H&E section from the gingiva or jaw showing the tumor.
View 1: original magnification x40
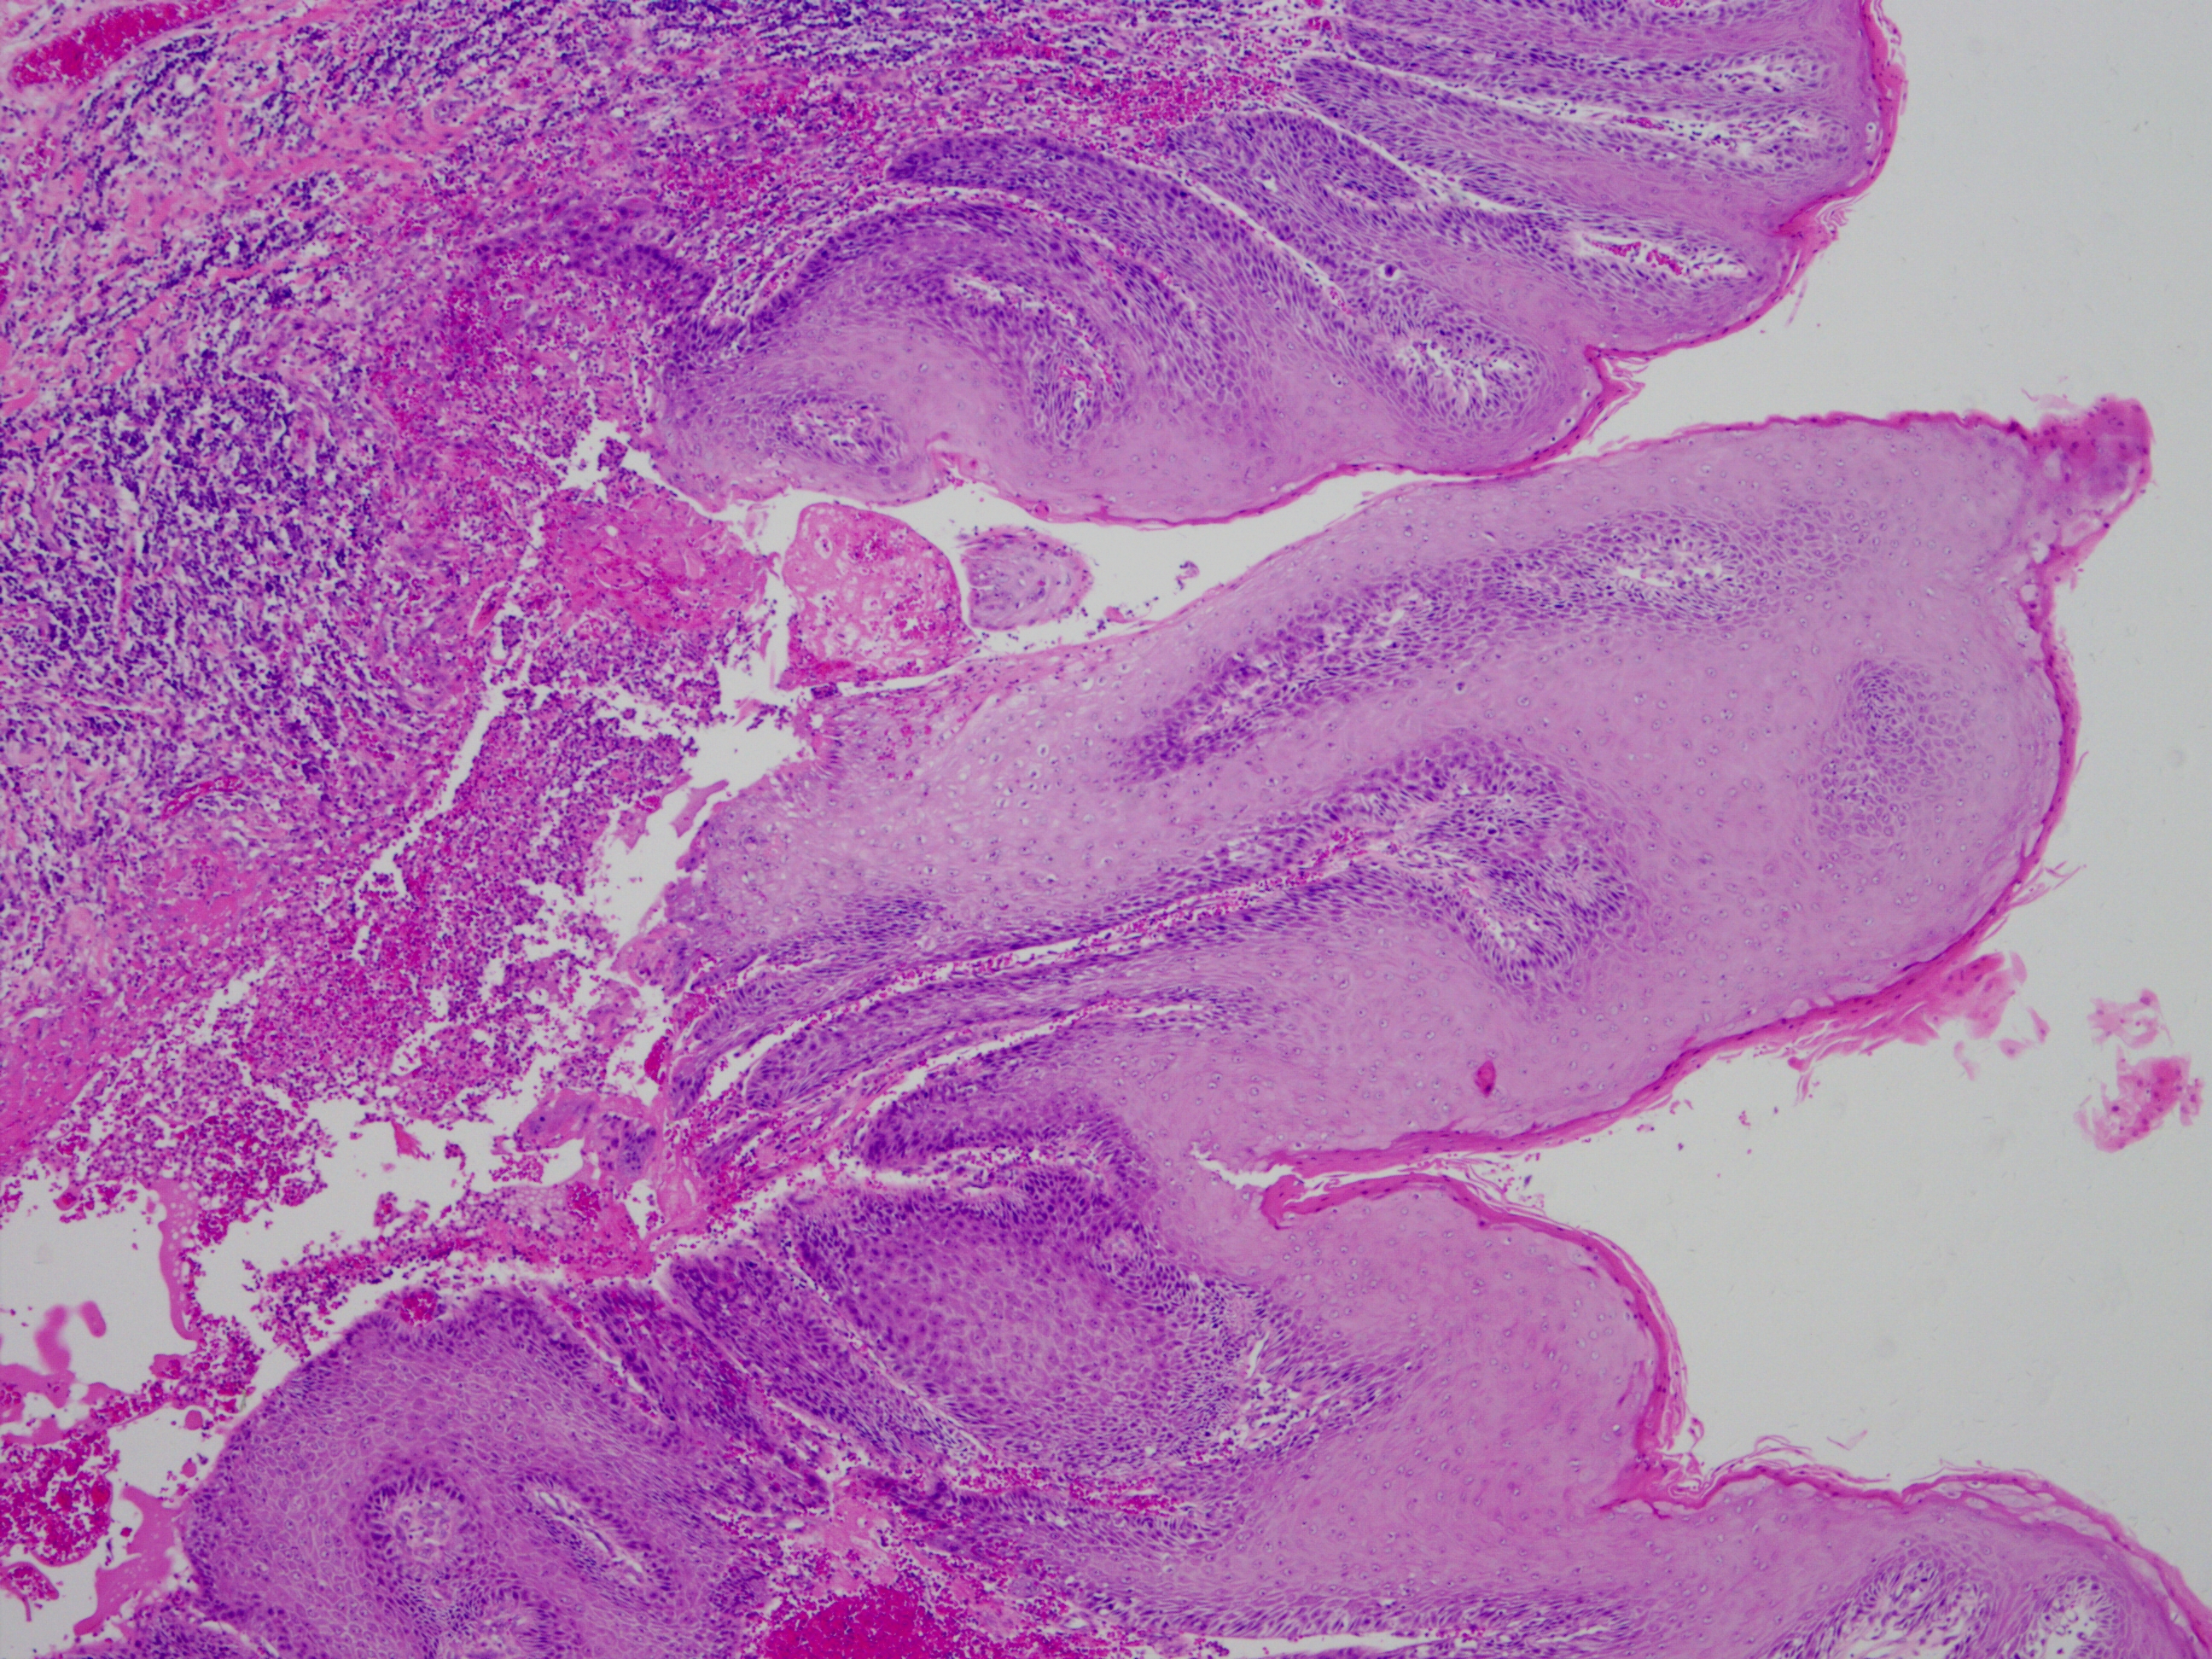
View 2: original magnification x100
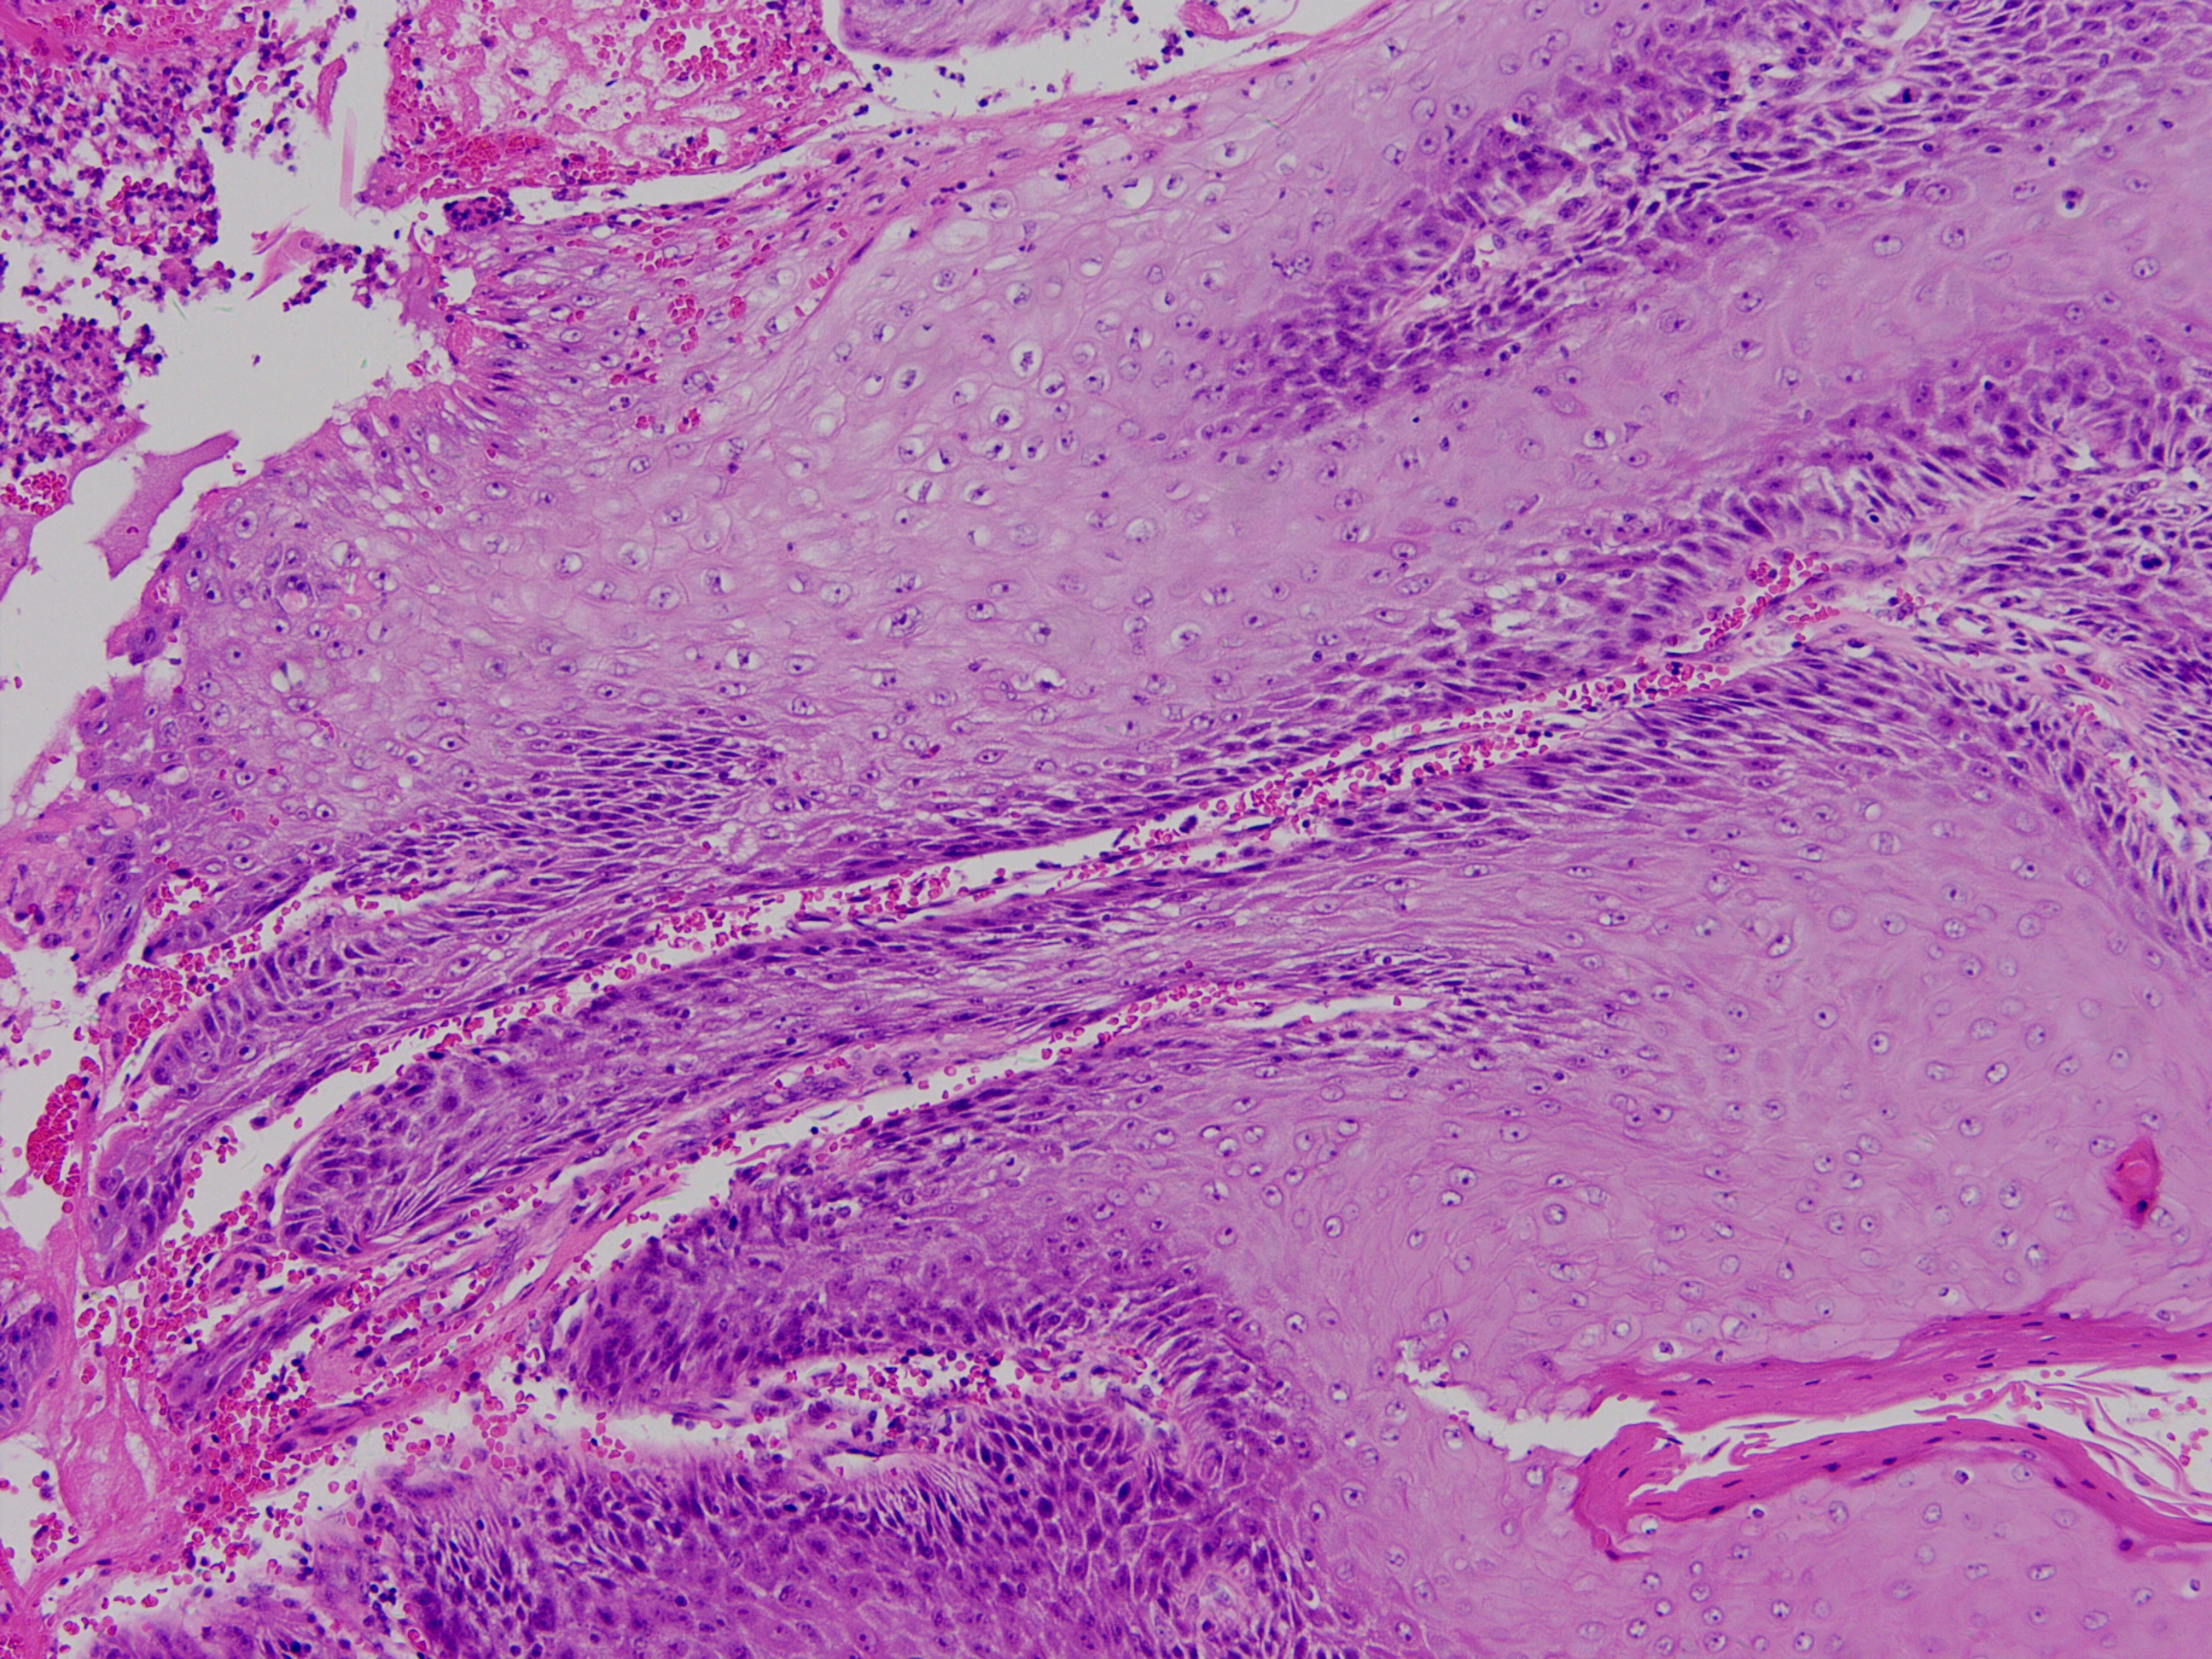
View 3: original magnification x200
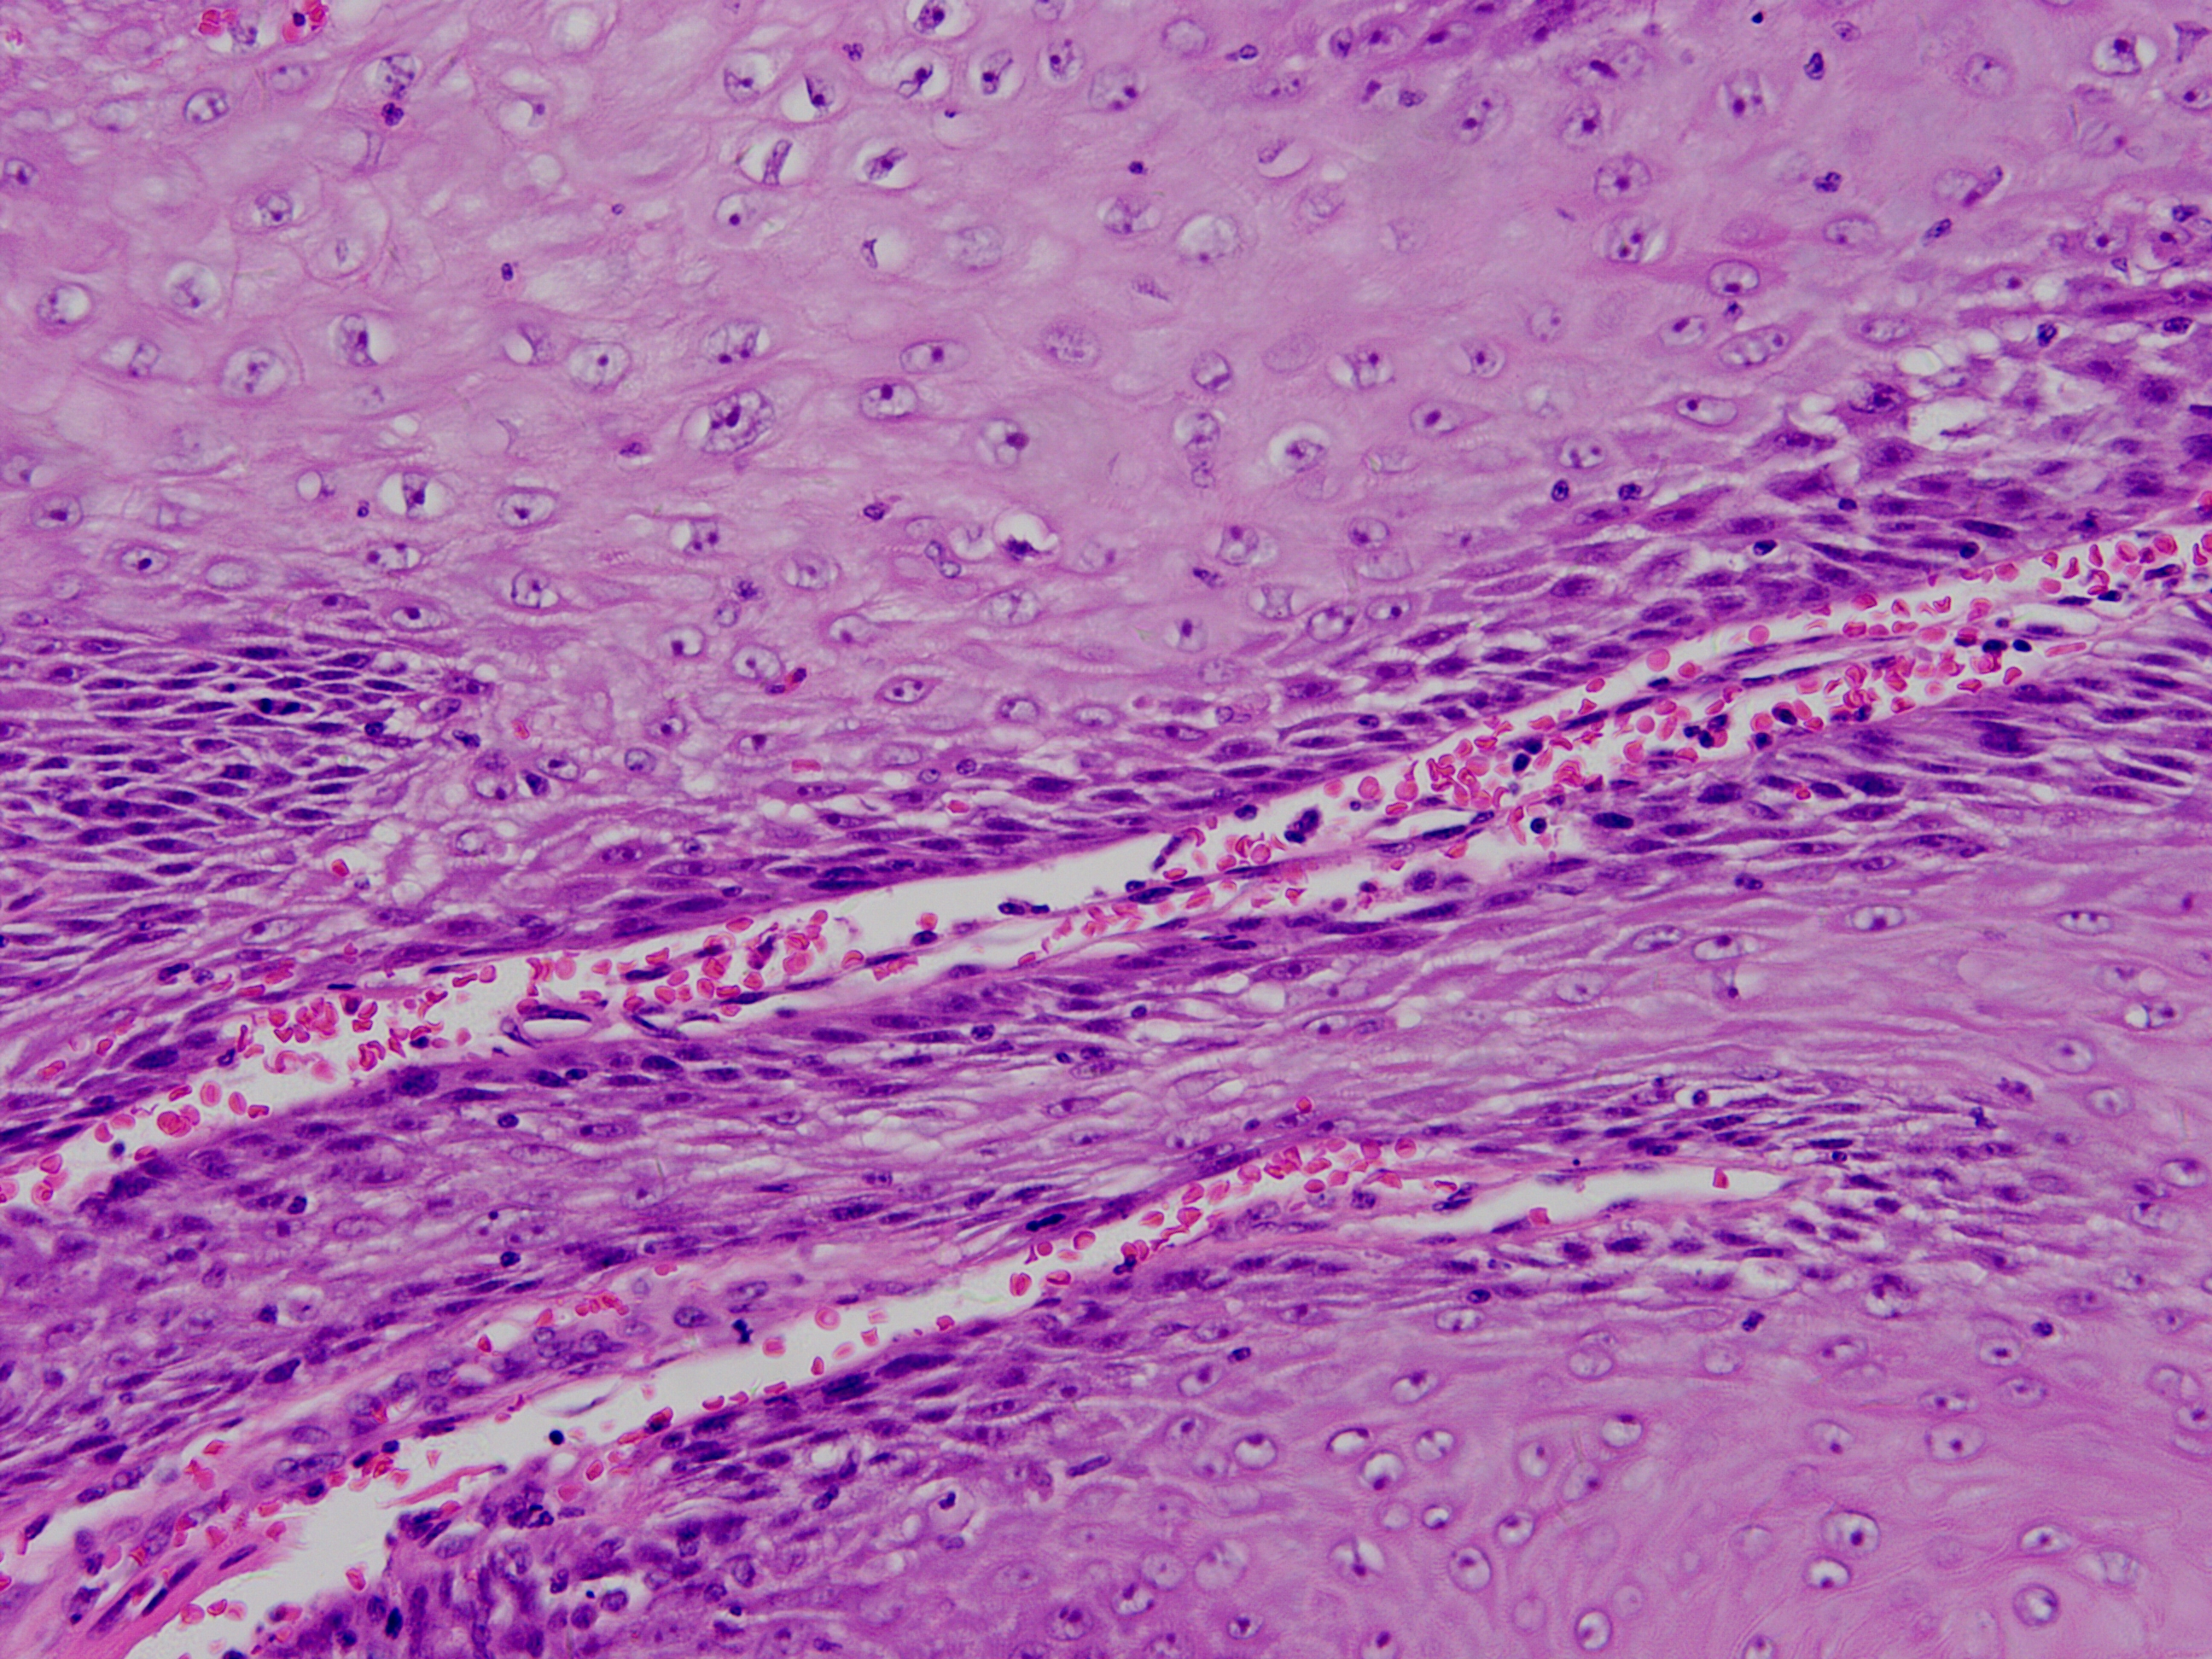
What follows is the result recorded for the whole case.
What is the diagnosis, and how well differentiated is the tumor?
Well differentiated squamous cell carcinoma (G1).